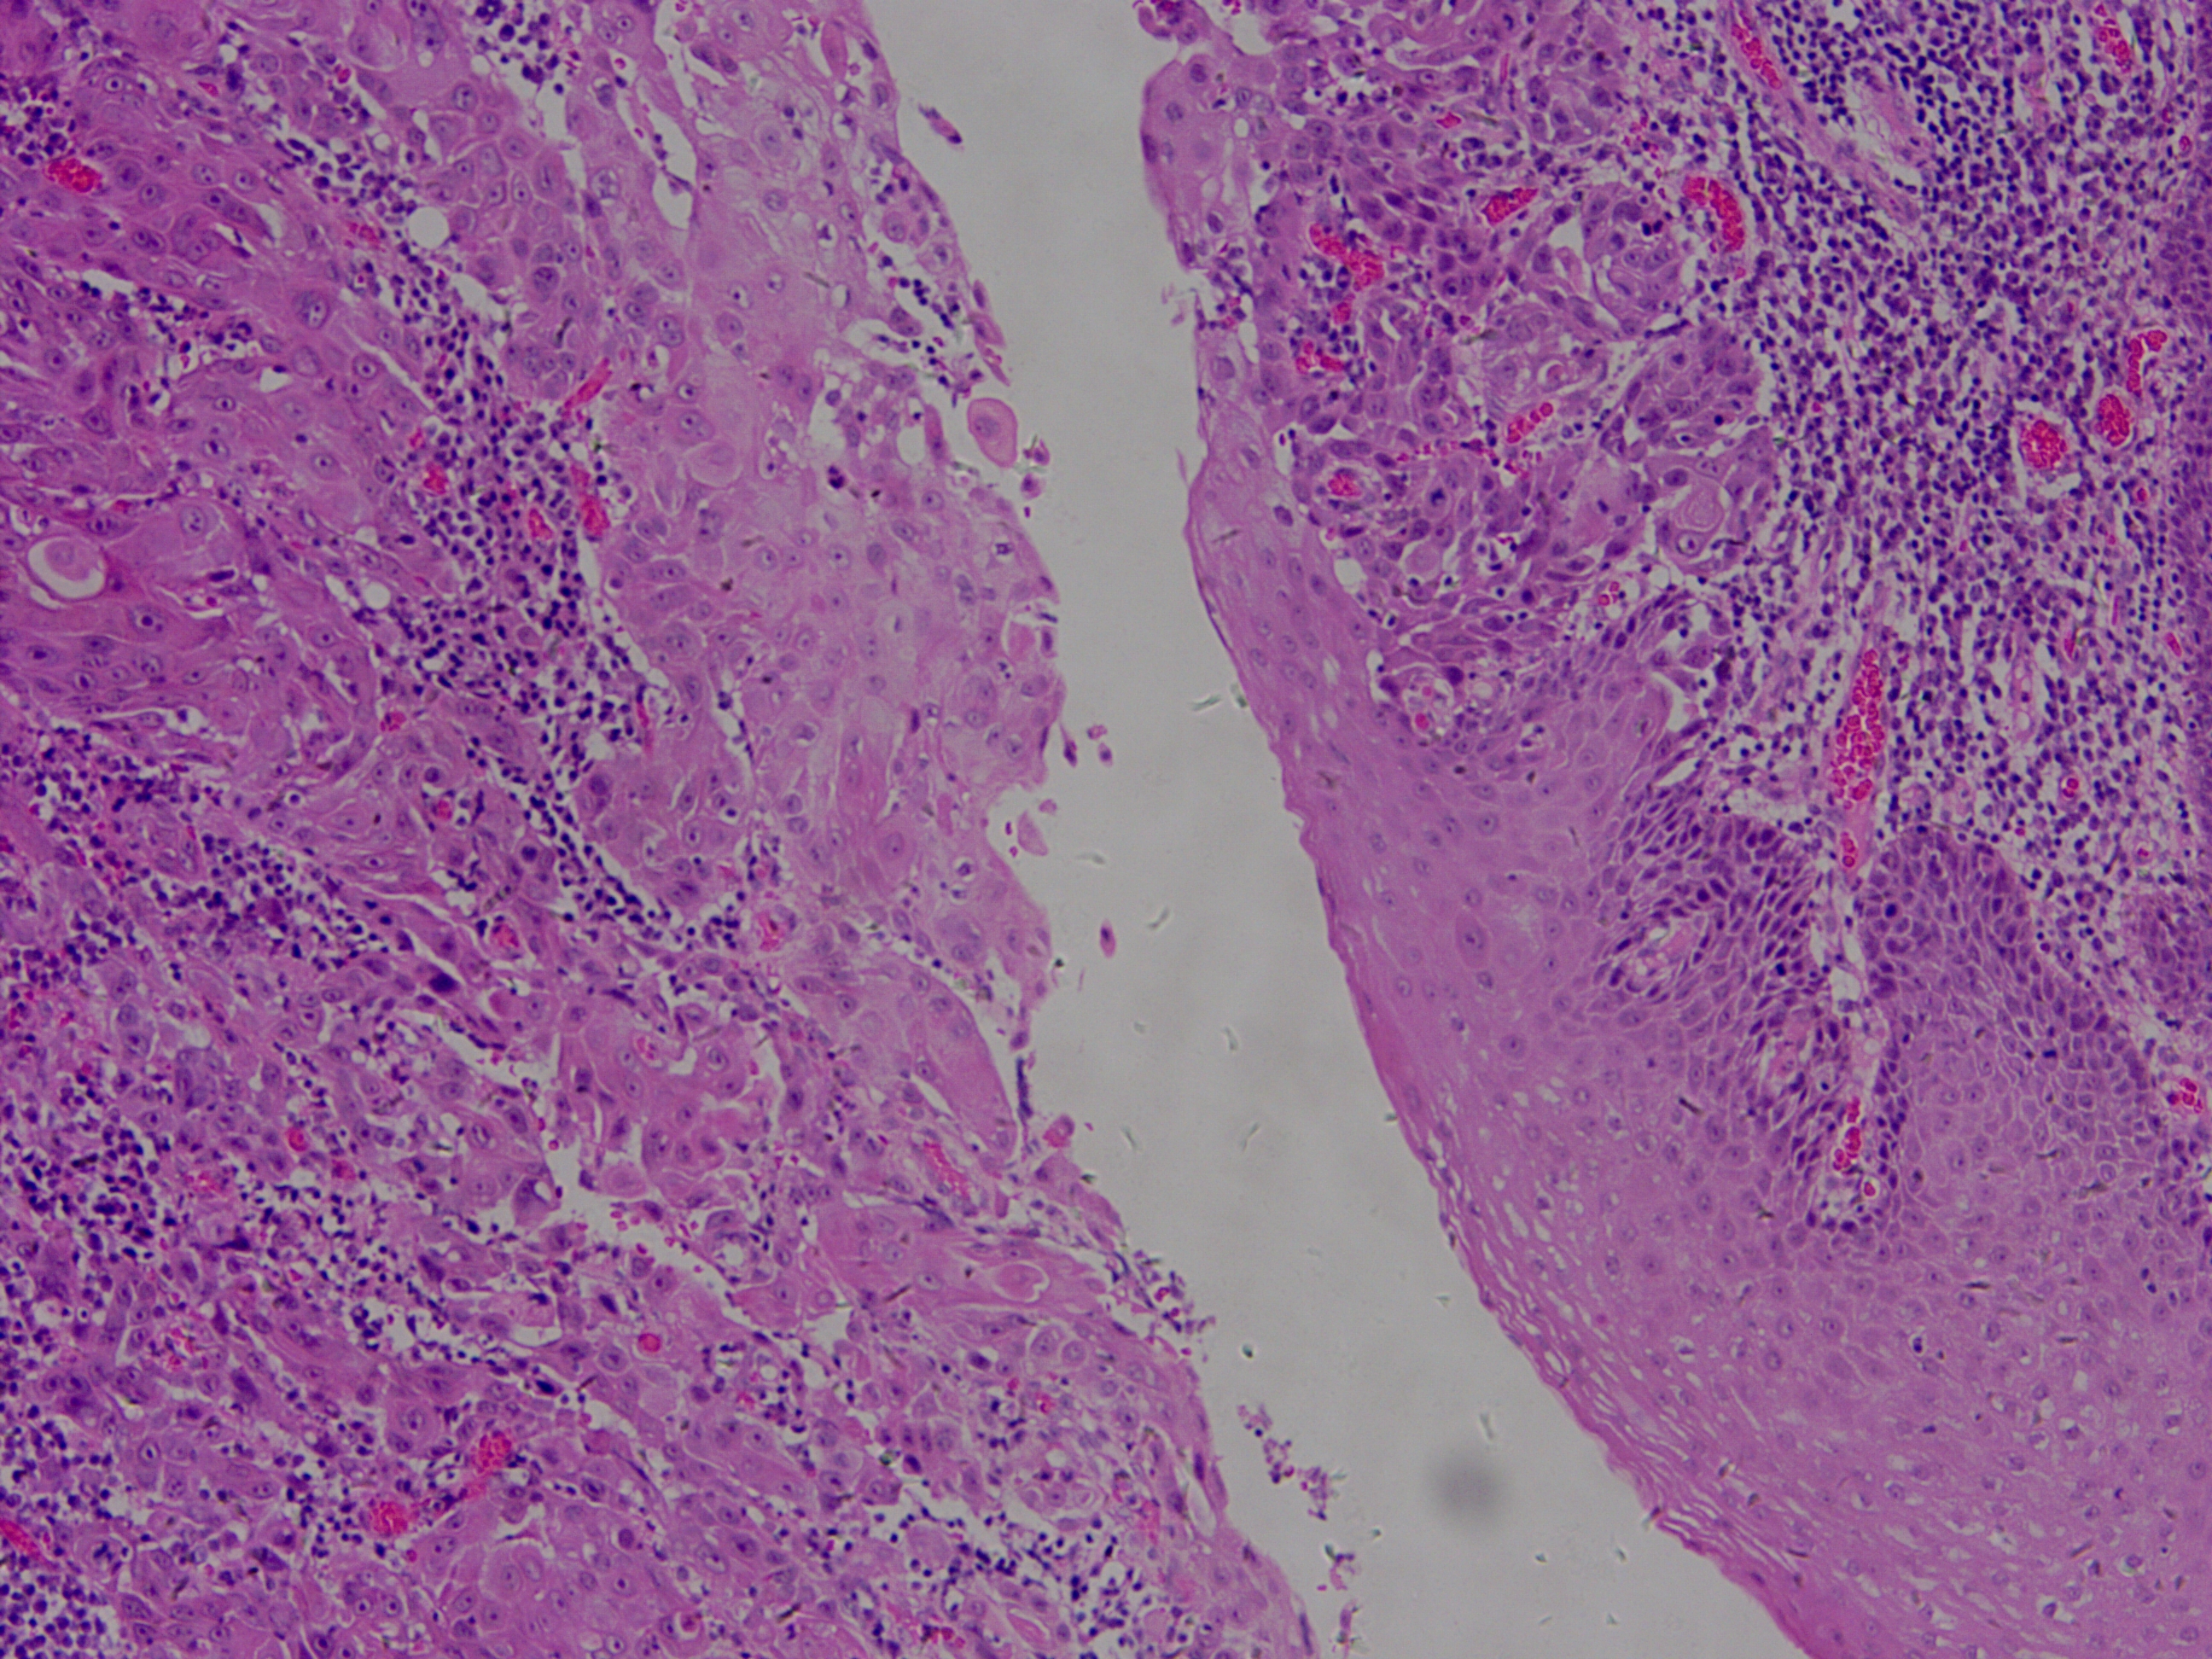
Image 1: H&E stain, total magnification 100×.
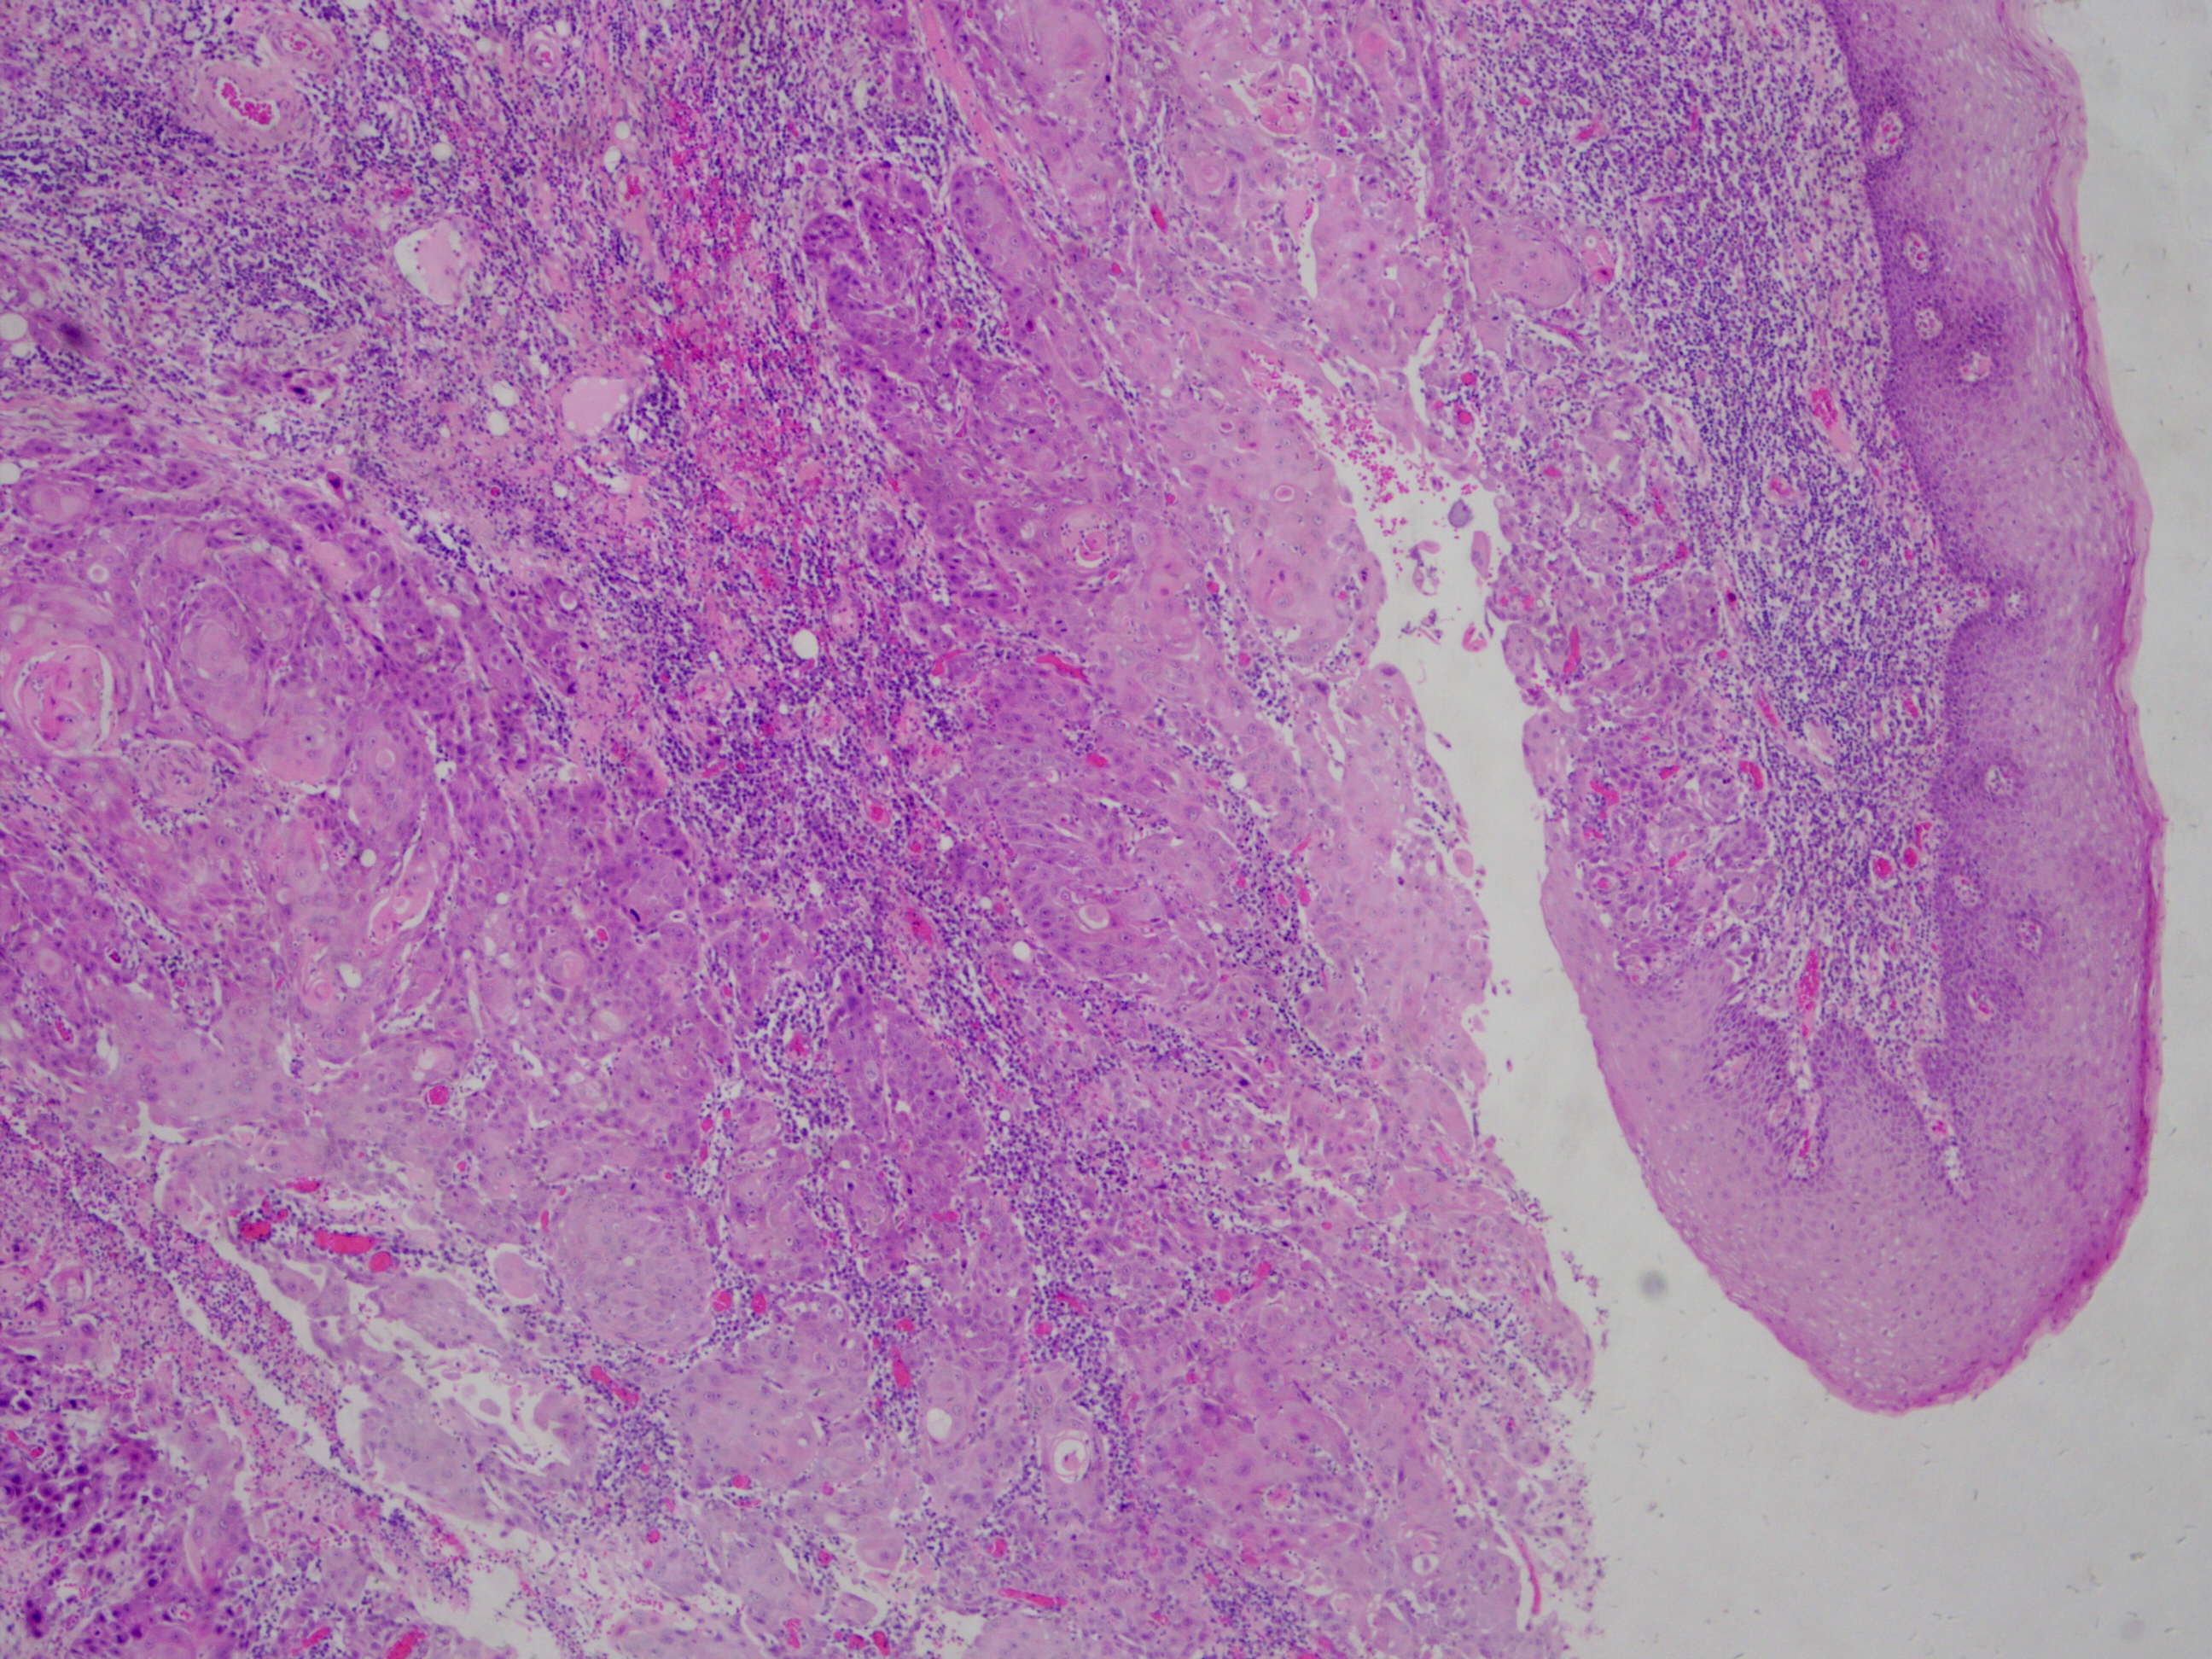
Image 2: H&E stain, total magnification 40×.
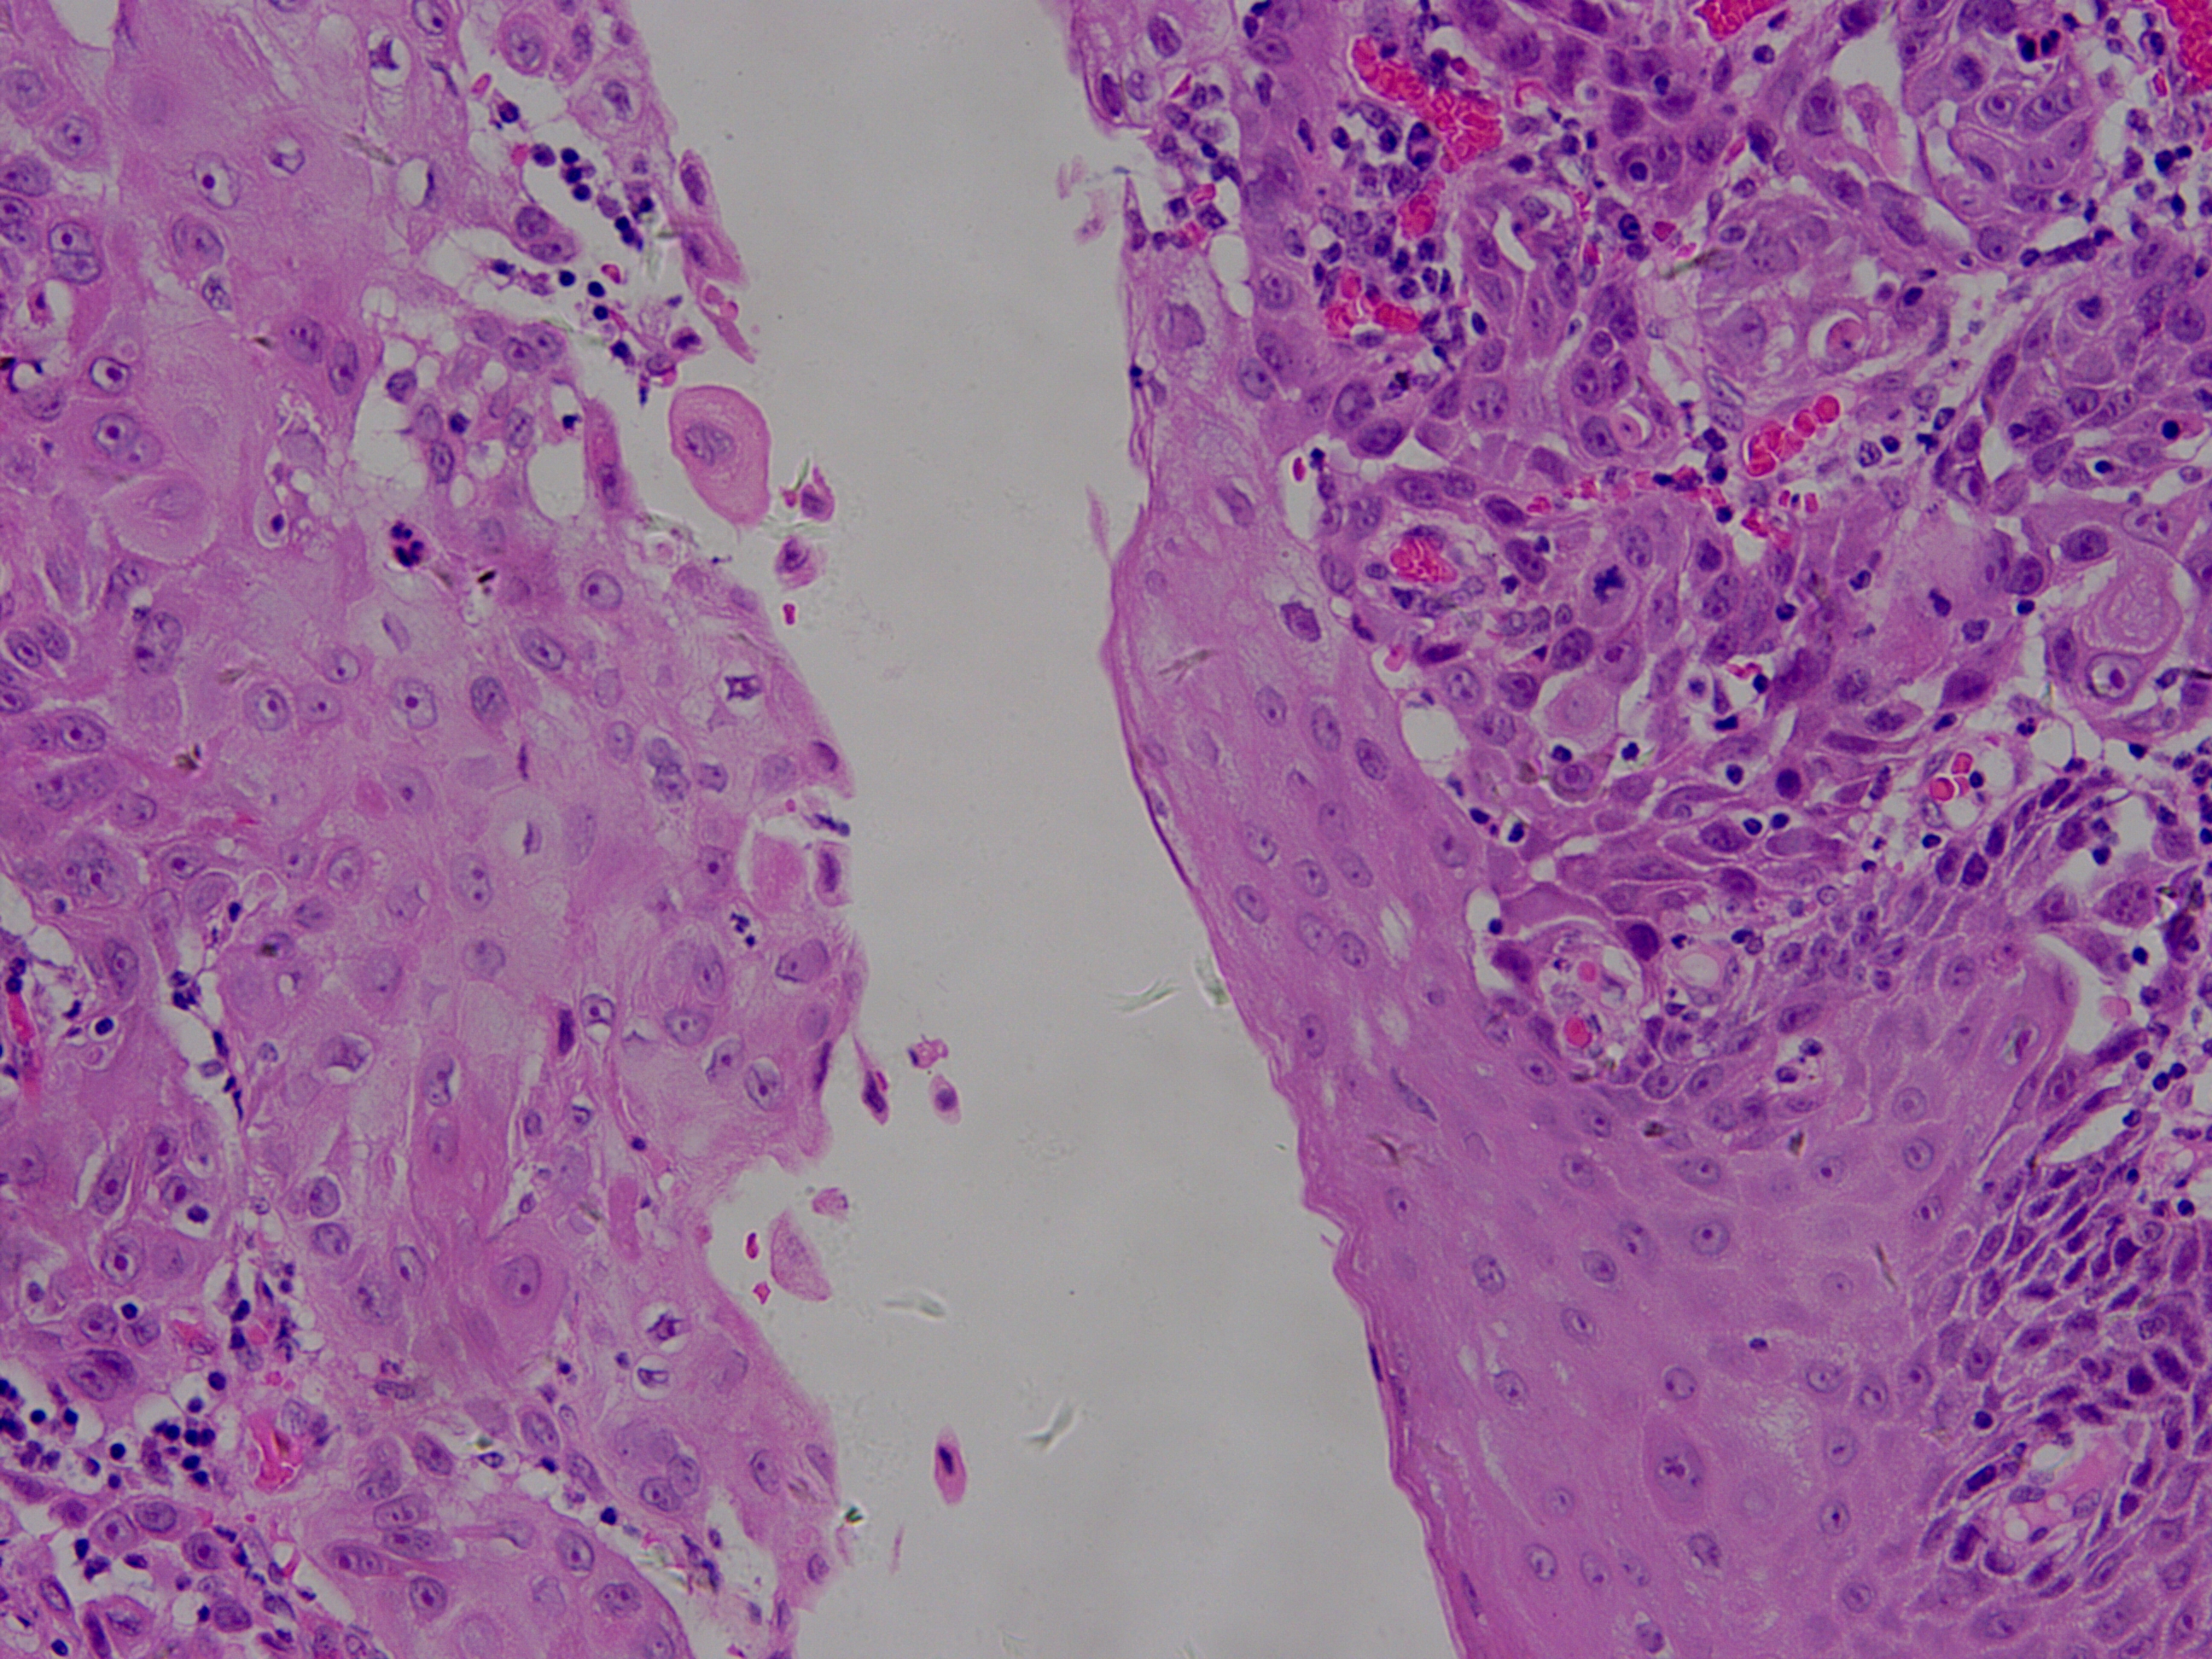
Image 3: H&E stain, total magnification 200×.
Formalin-fixed, paraffin-embedded tissue from the oropharynx or palate, stained with H&E; three microscope photos from the lesion.
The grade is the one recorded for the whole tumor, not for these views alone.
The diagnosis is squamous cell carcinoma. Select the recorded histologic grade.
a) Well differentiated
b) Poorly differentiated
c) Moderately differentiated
Well differentiated (option a).